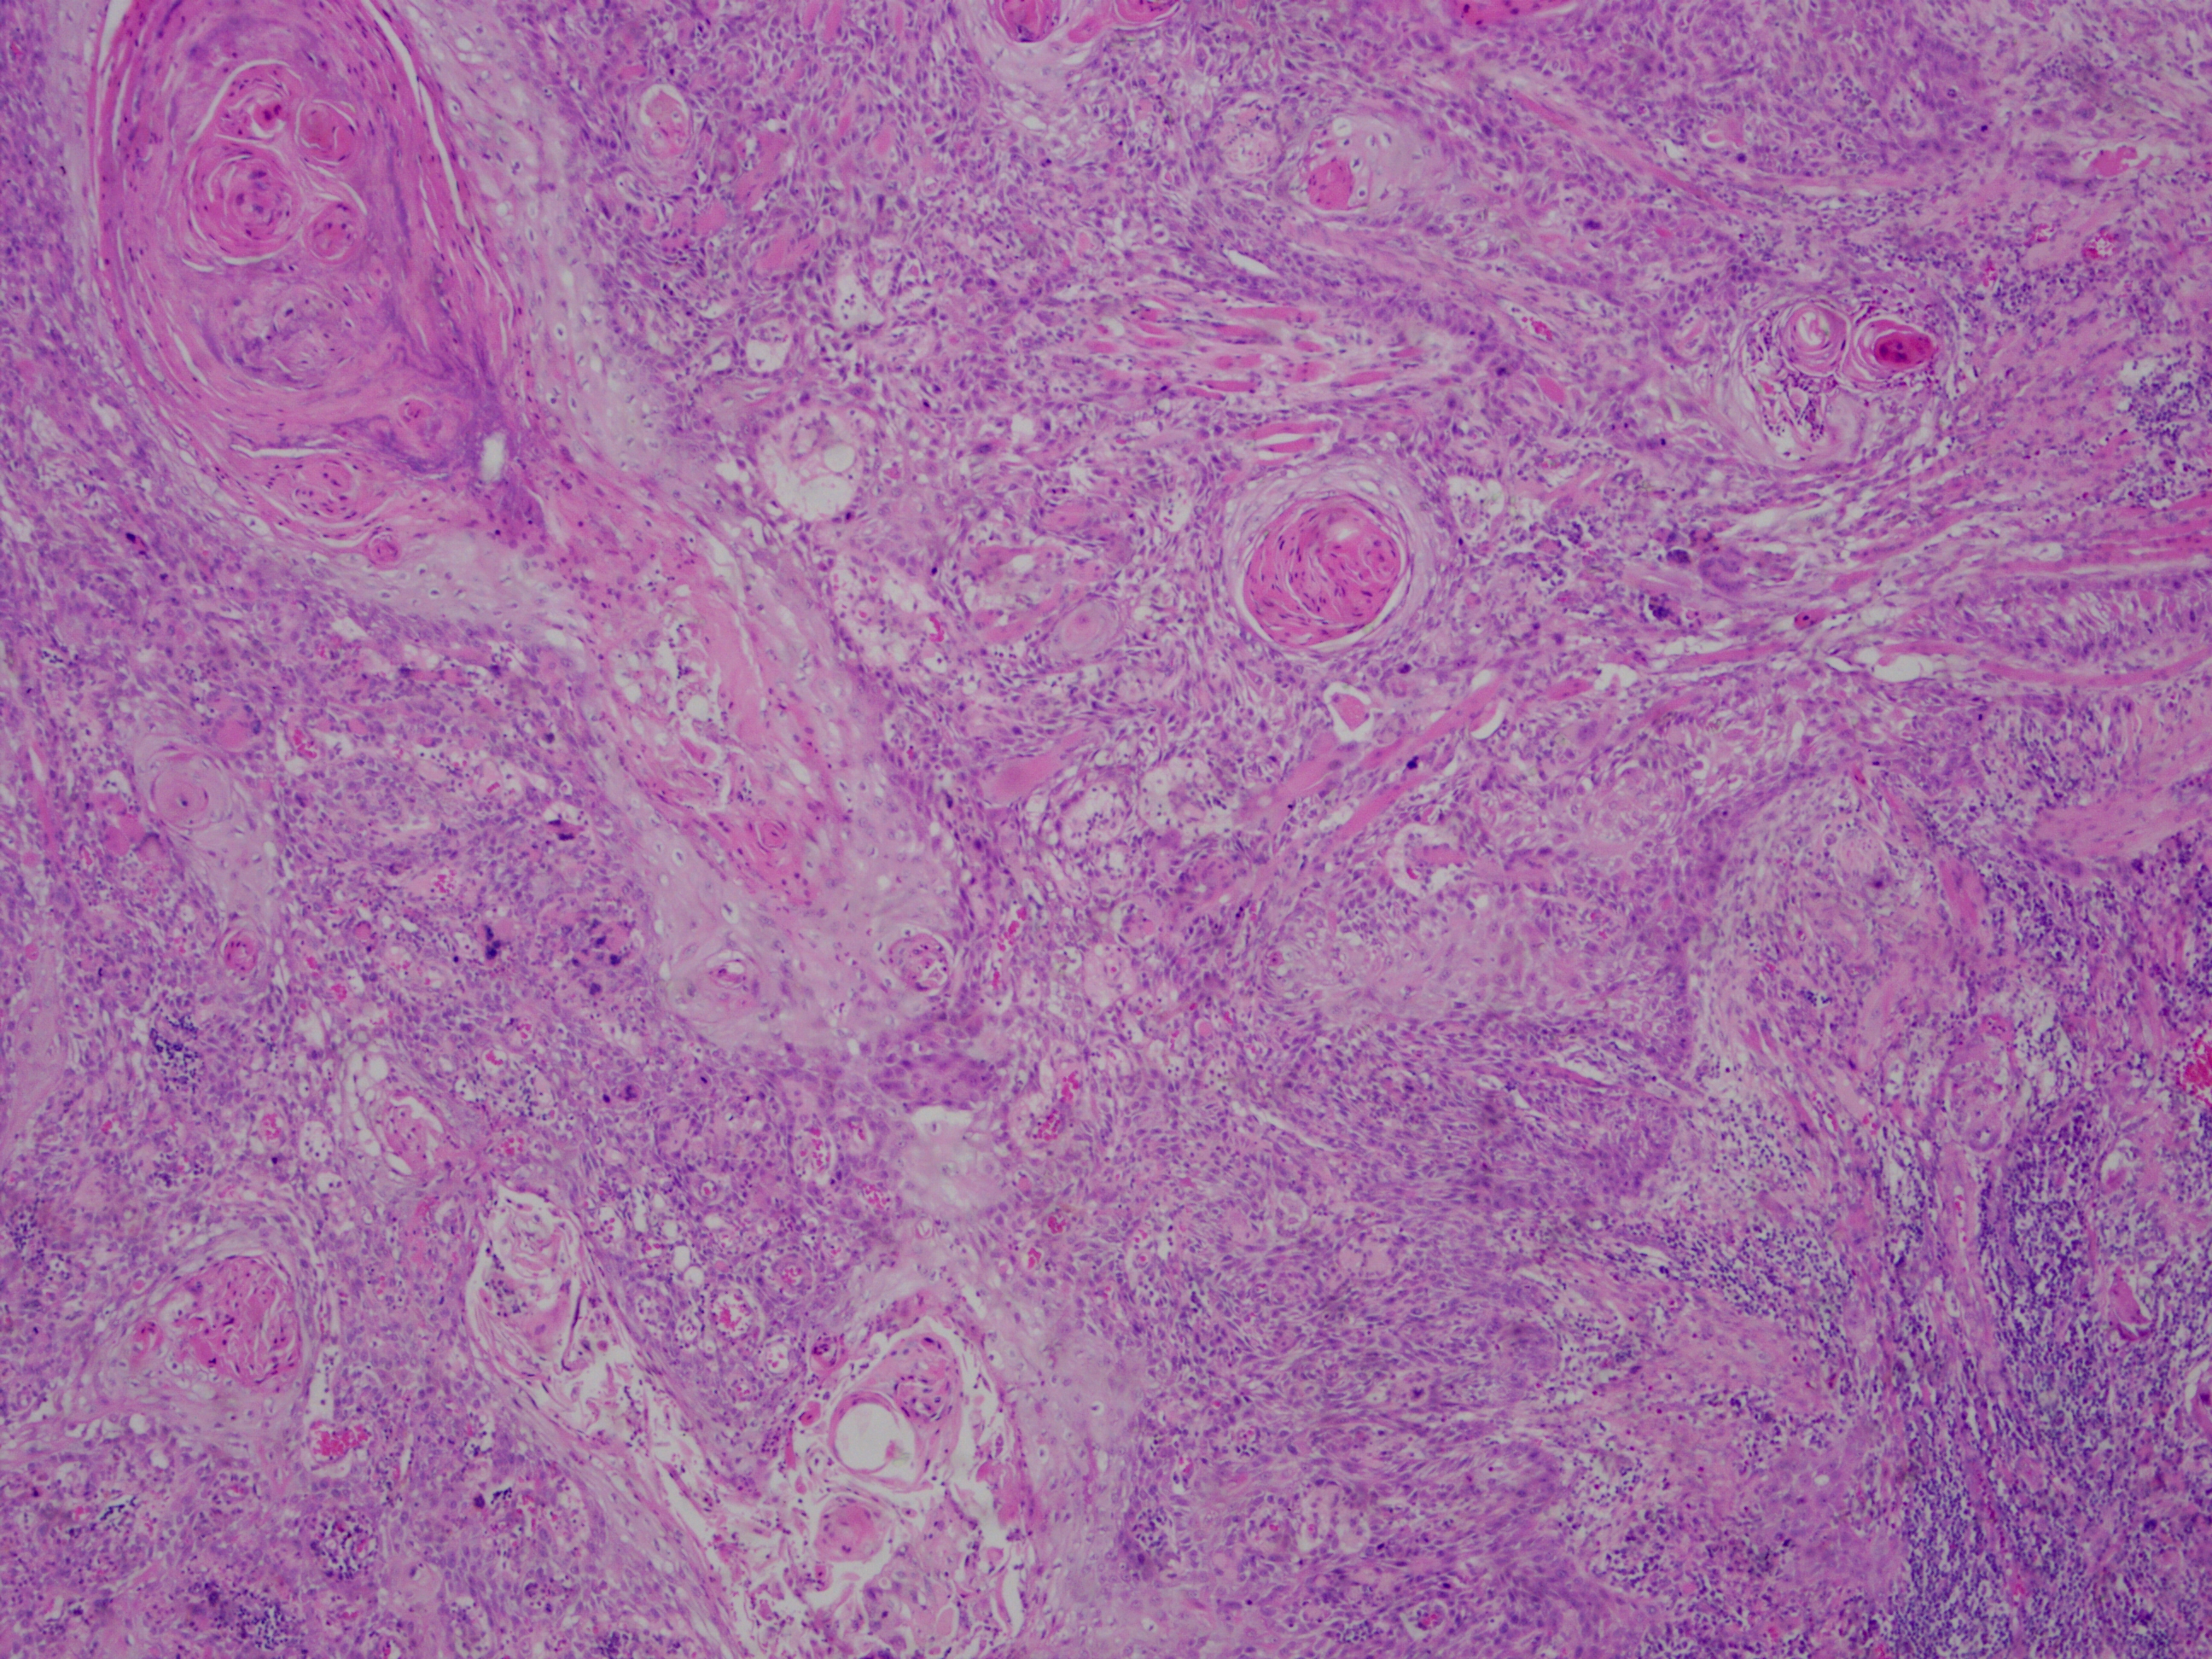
Above: total magnification 40×.
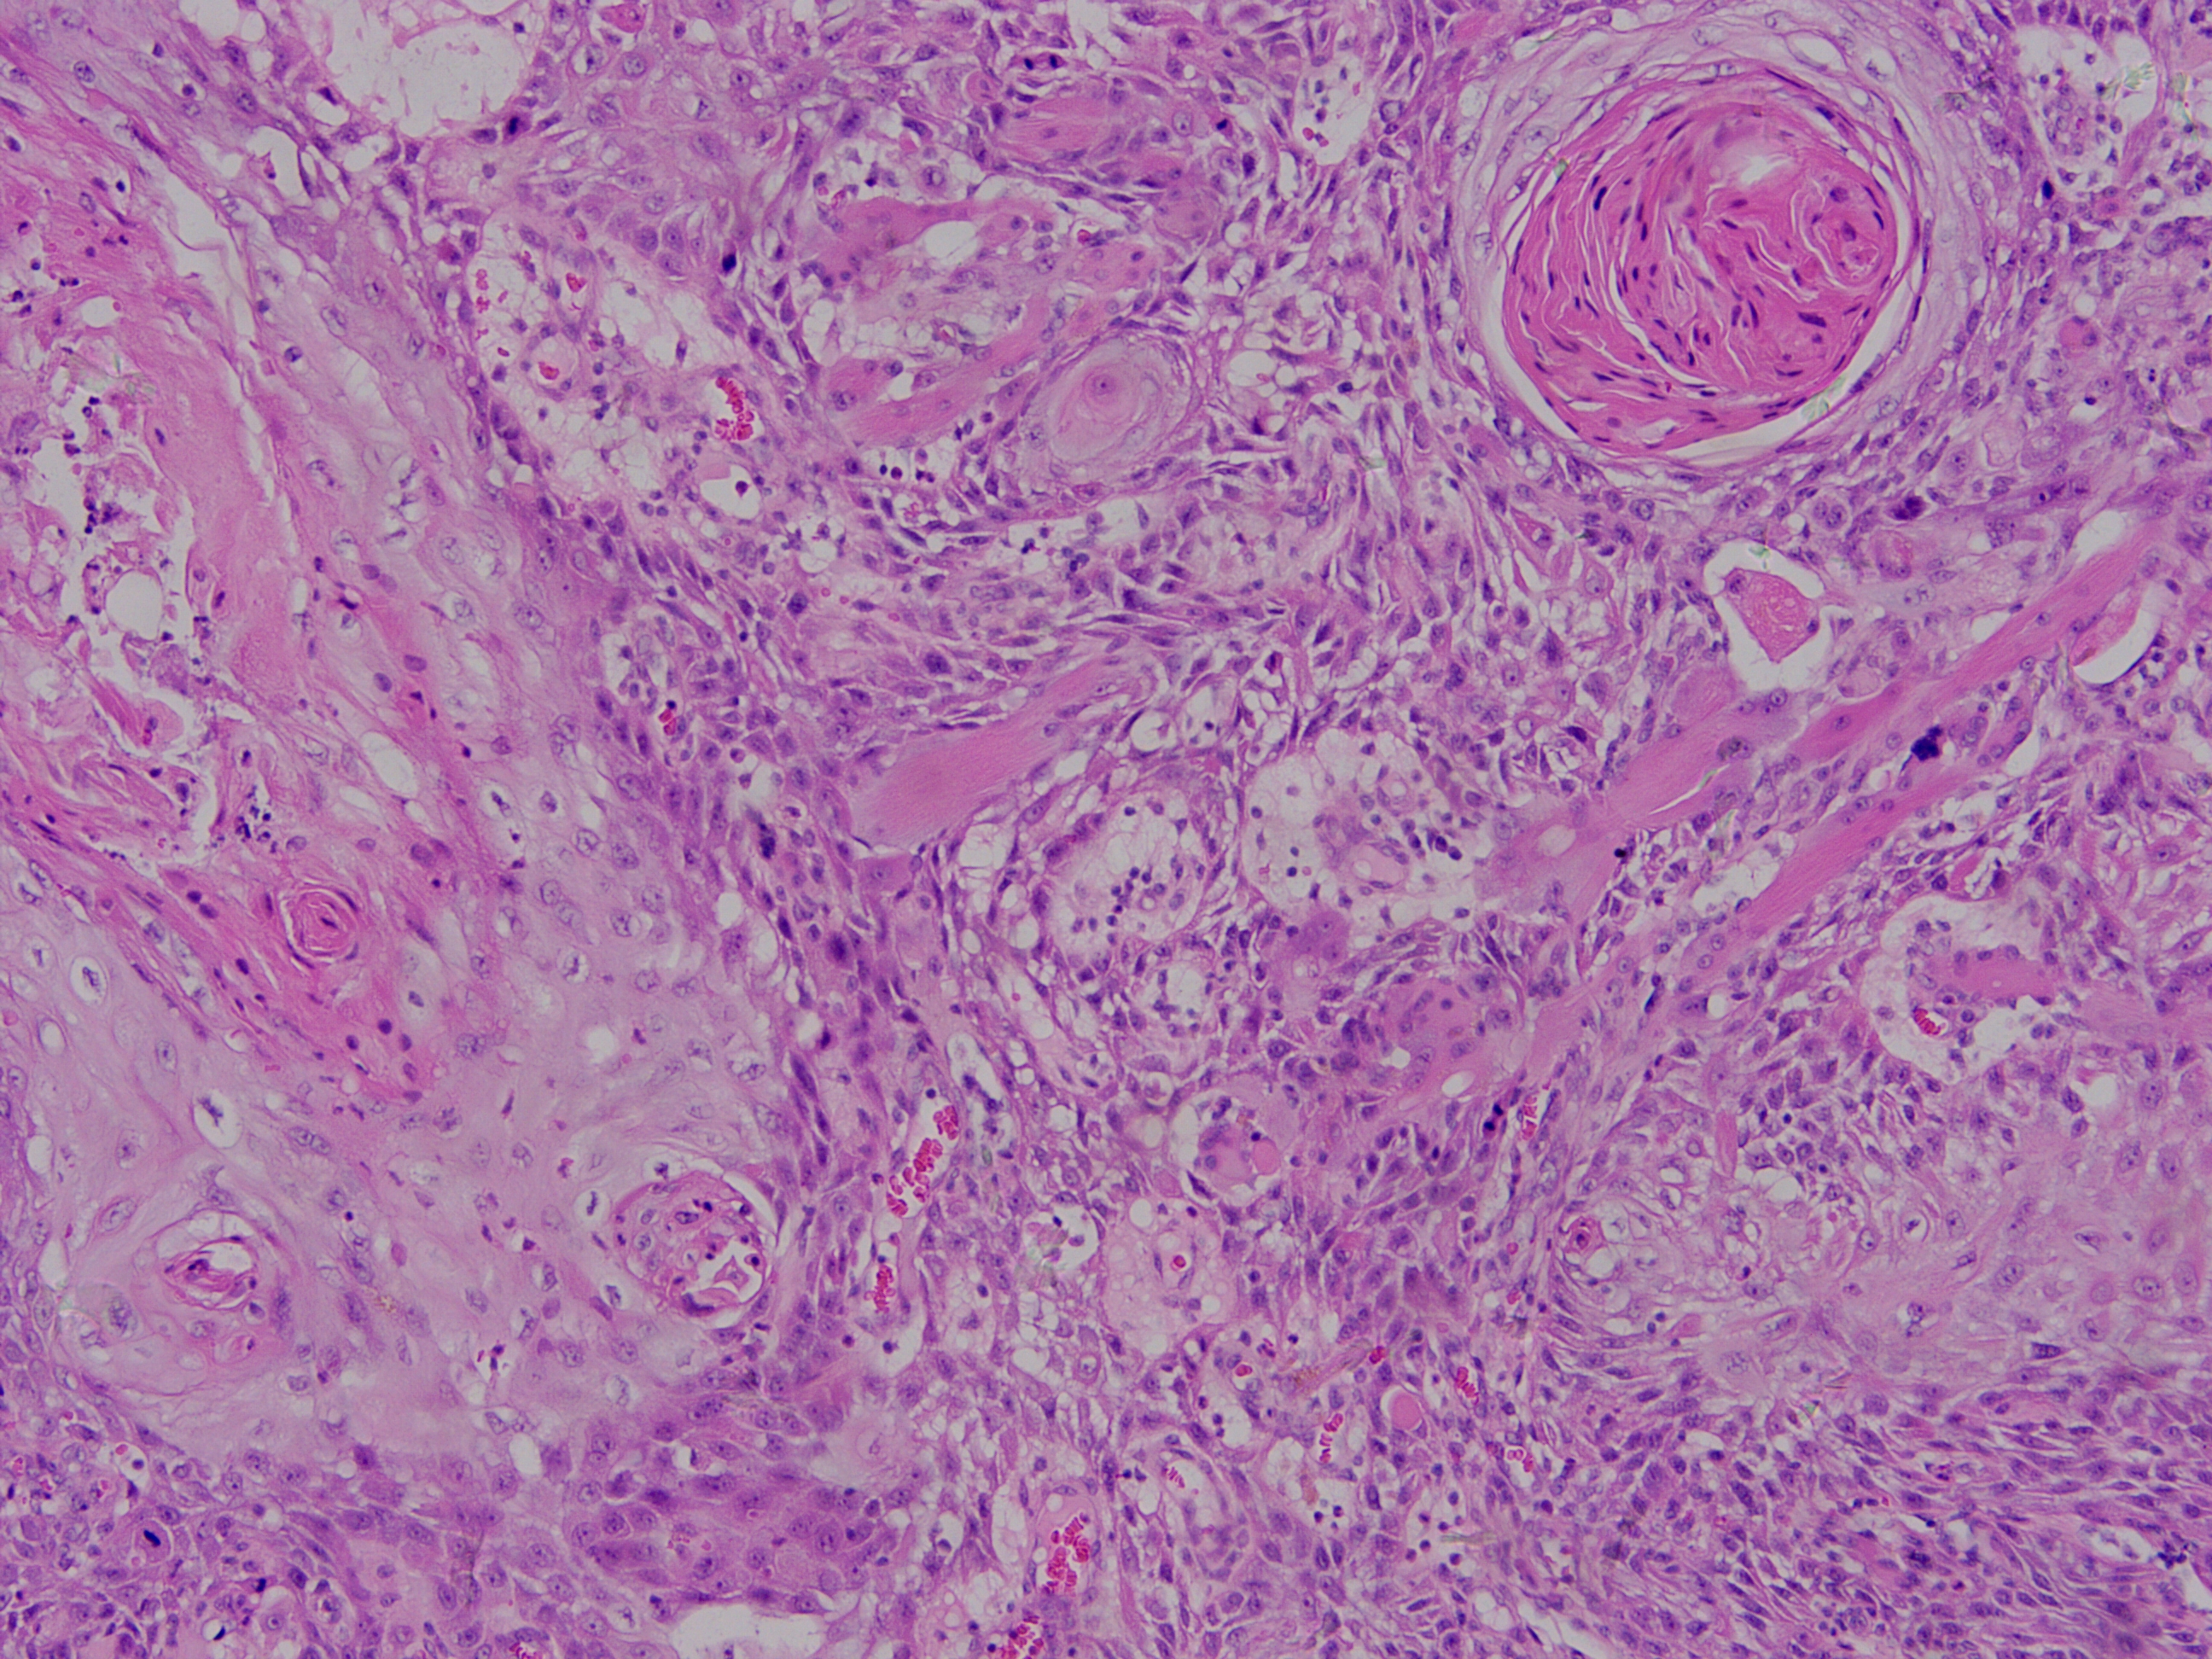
Above: total magnification 100×.
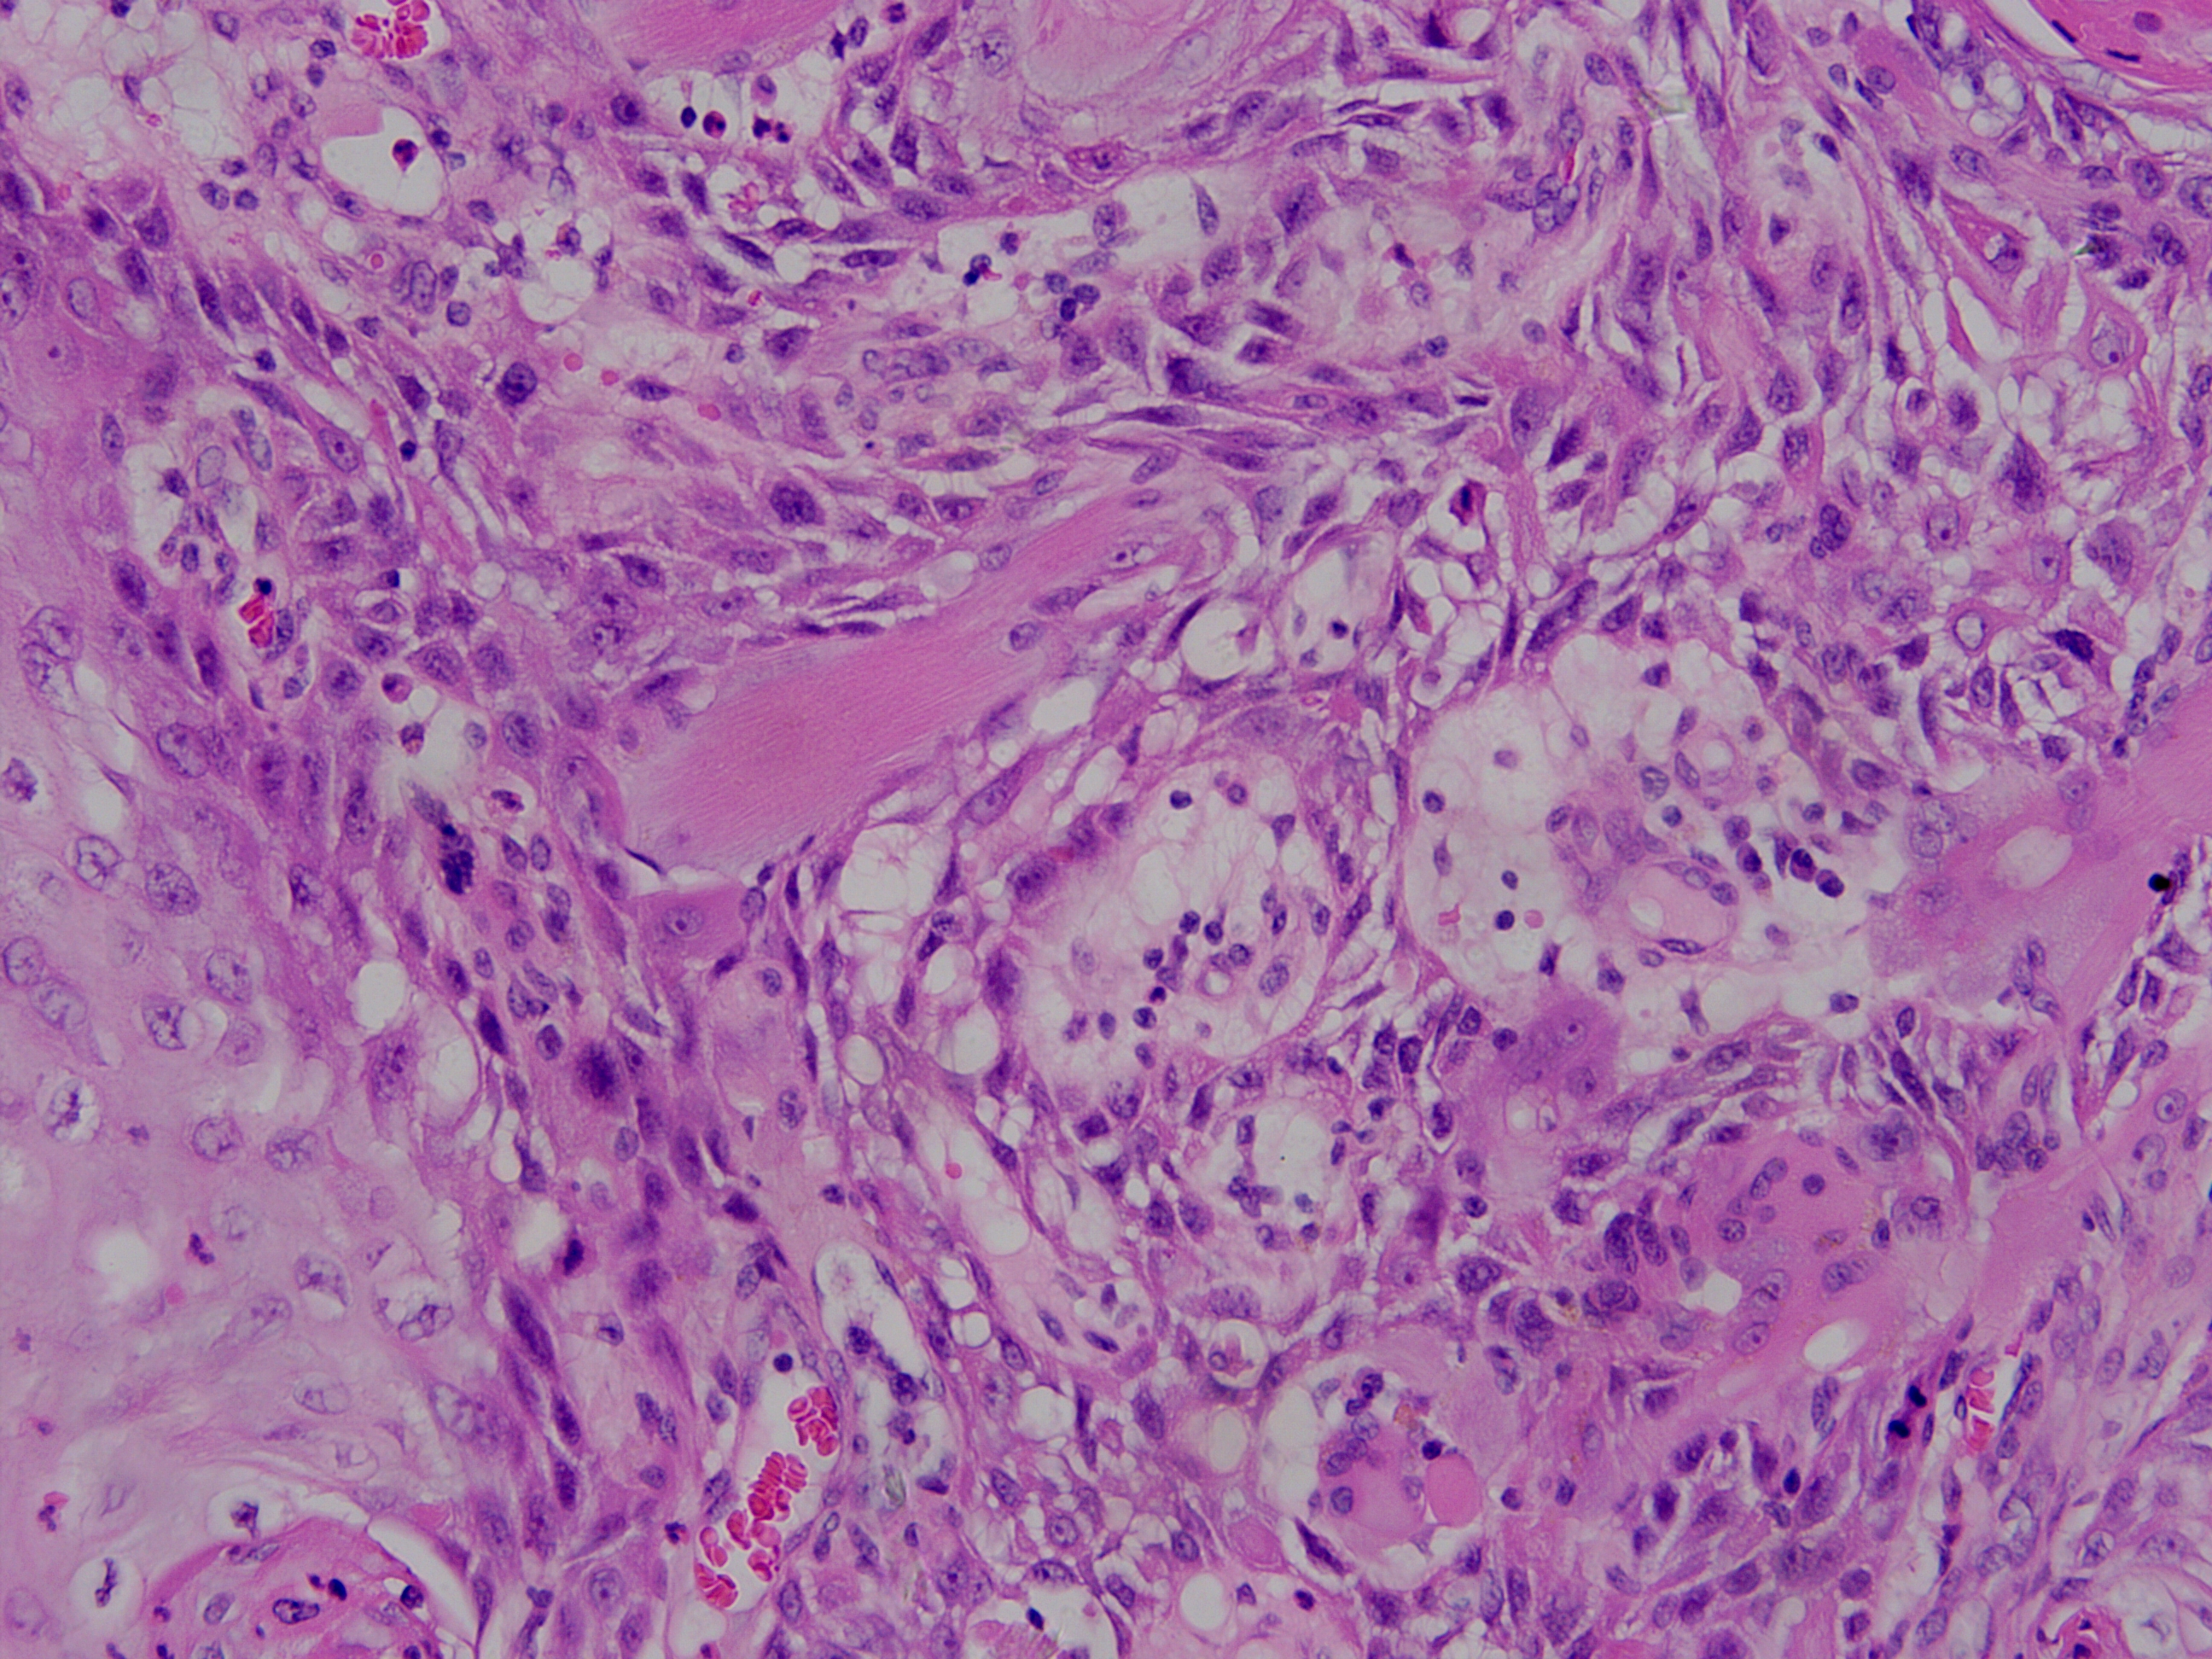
Above: total magnification 200×.
Paraffin section from the tongue, H&E: three views of one area from the core of the tumor.
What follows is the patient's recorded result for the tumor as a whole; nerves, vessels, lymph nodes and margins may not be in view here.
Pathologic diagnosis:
Well differentiated oral squamous cell carcinoma.
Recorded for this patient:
No evidence of perineural invasion (PNI), vascular invasion or lymph node metastasis is recorded. The surgical margin was negative.